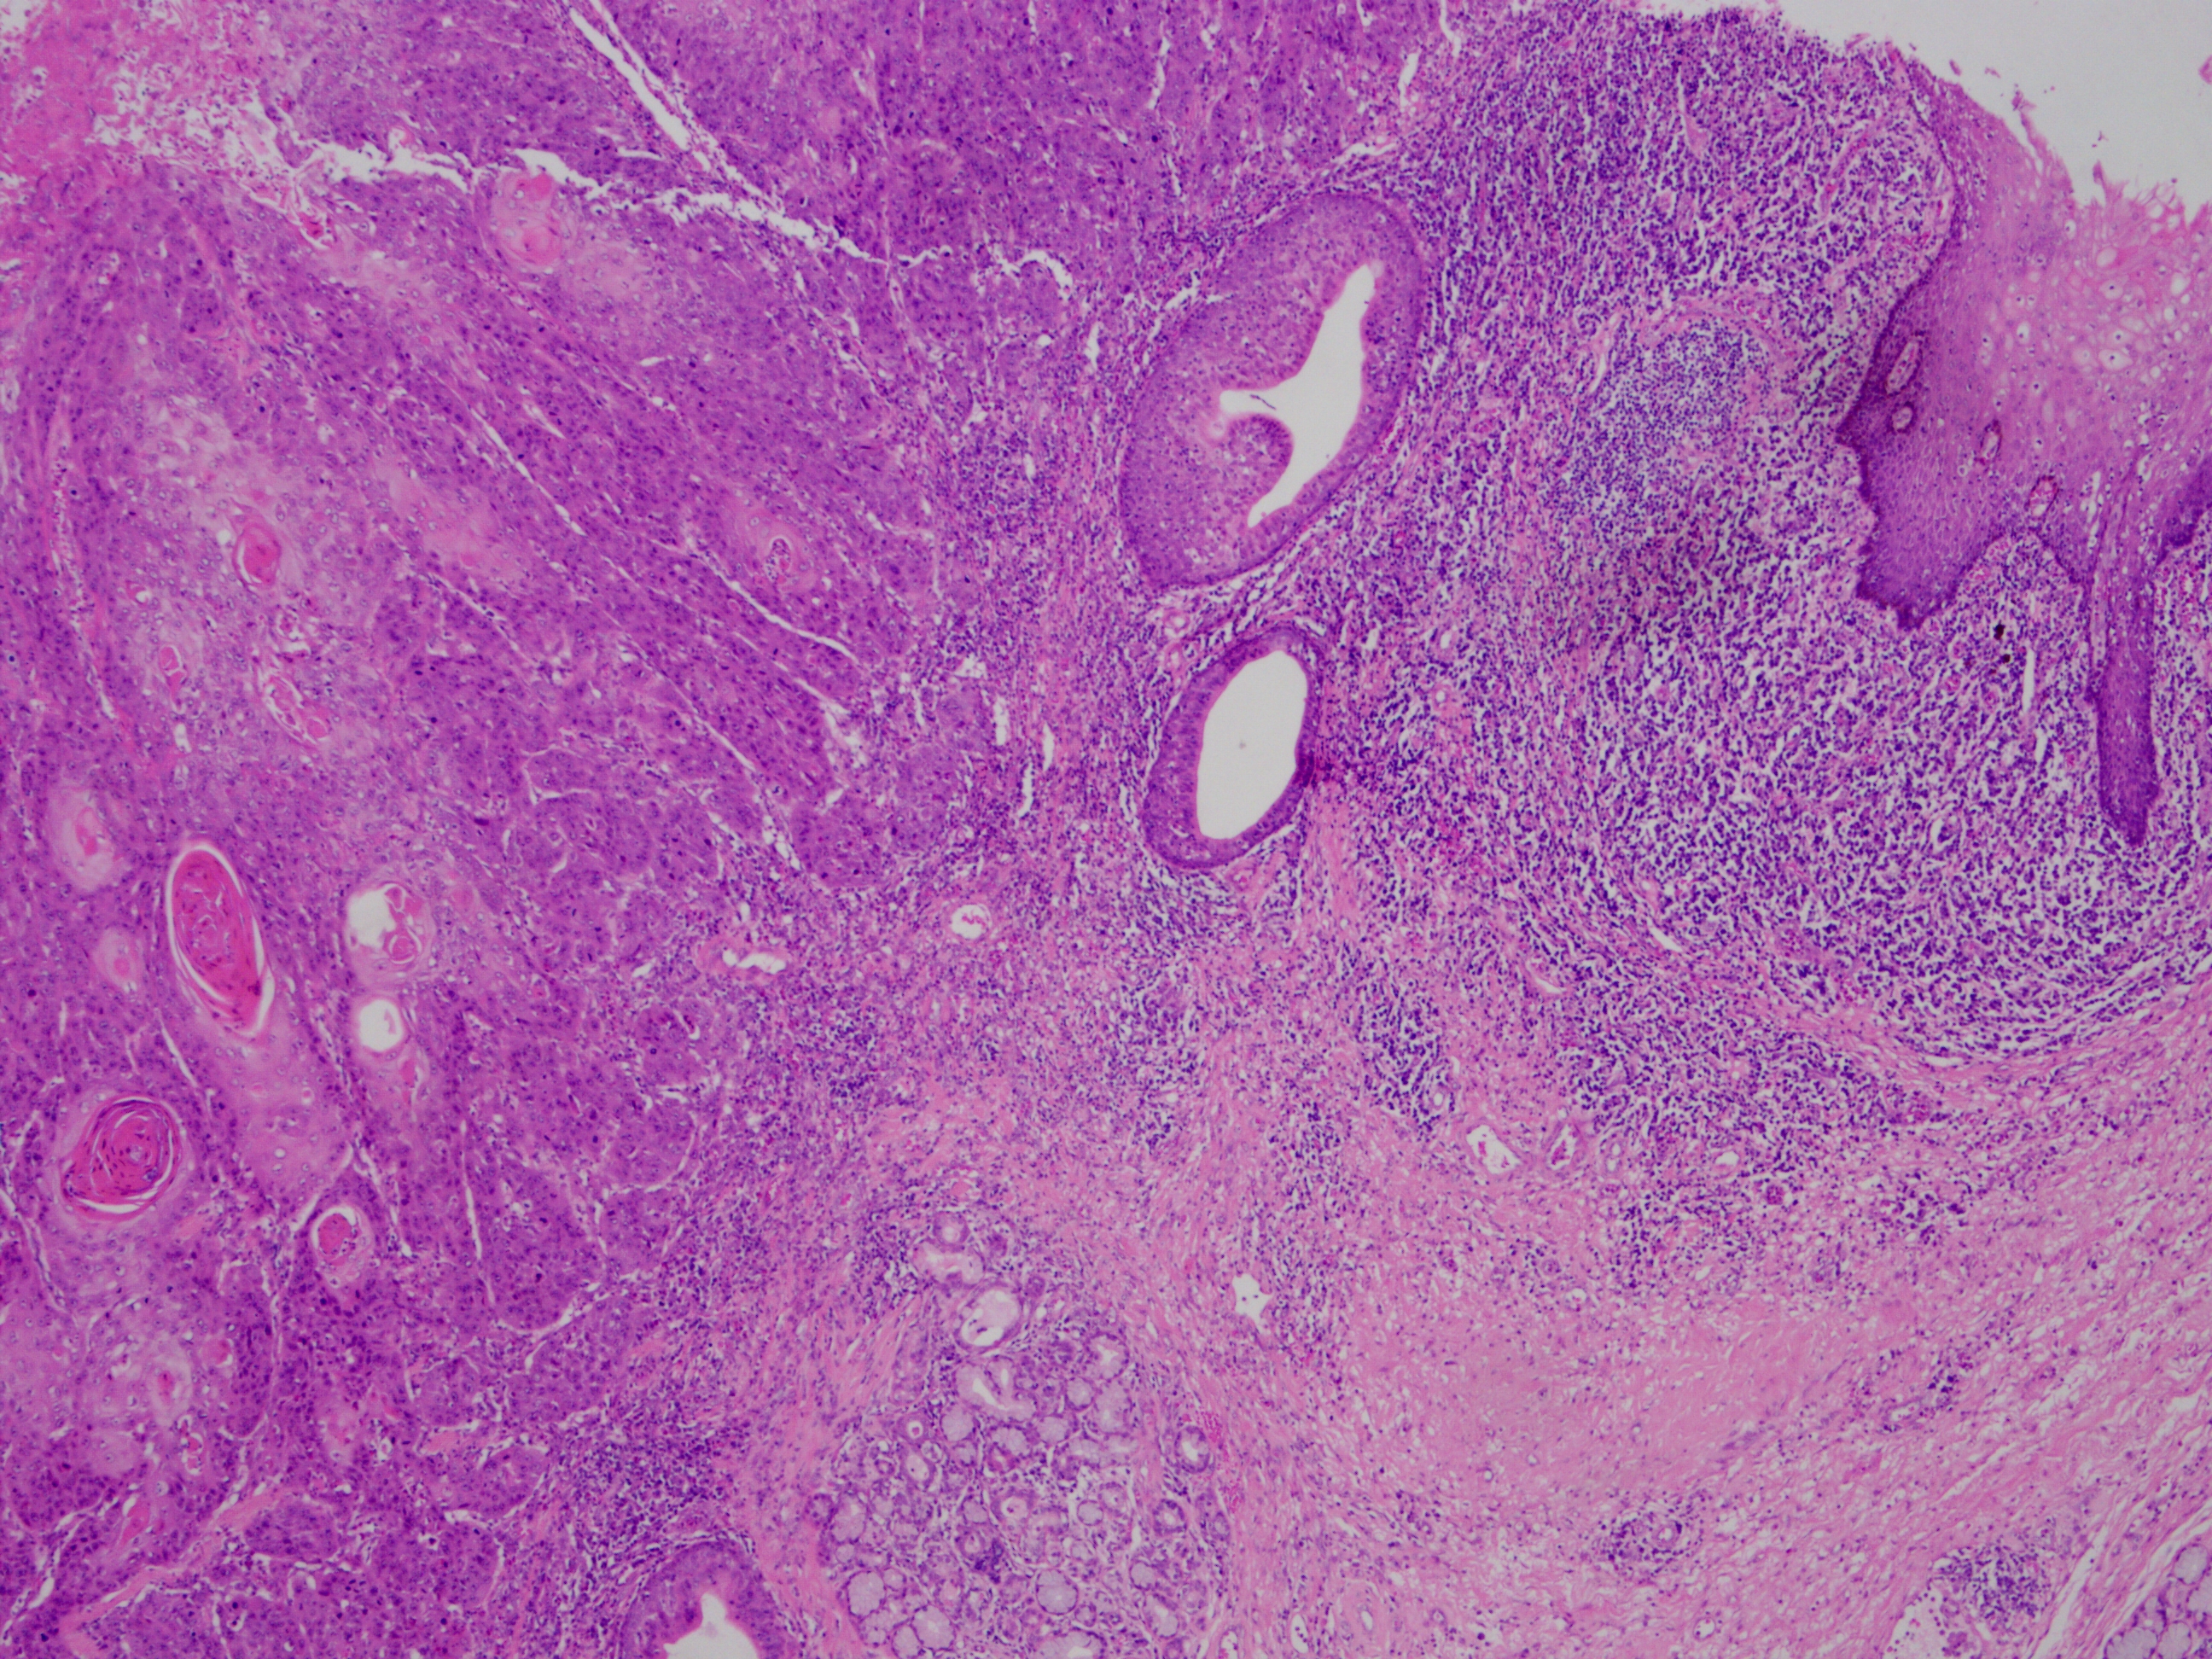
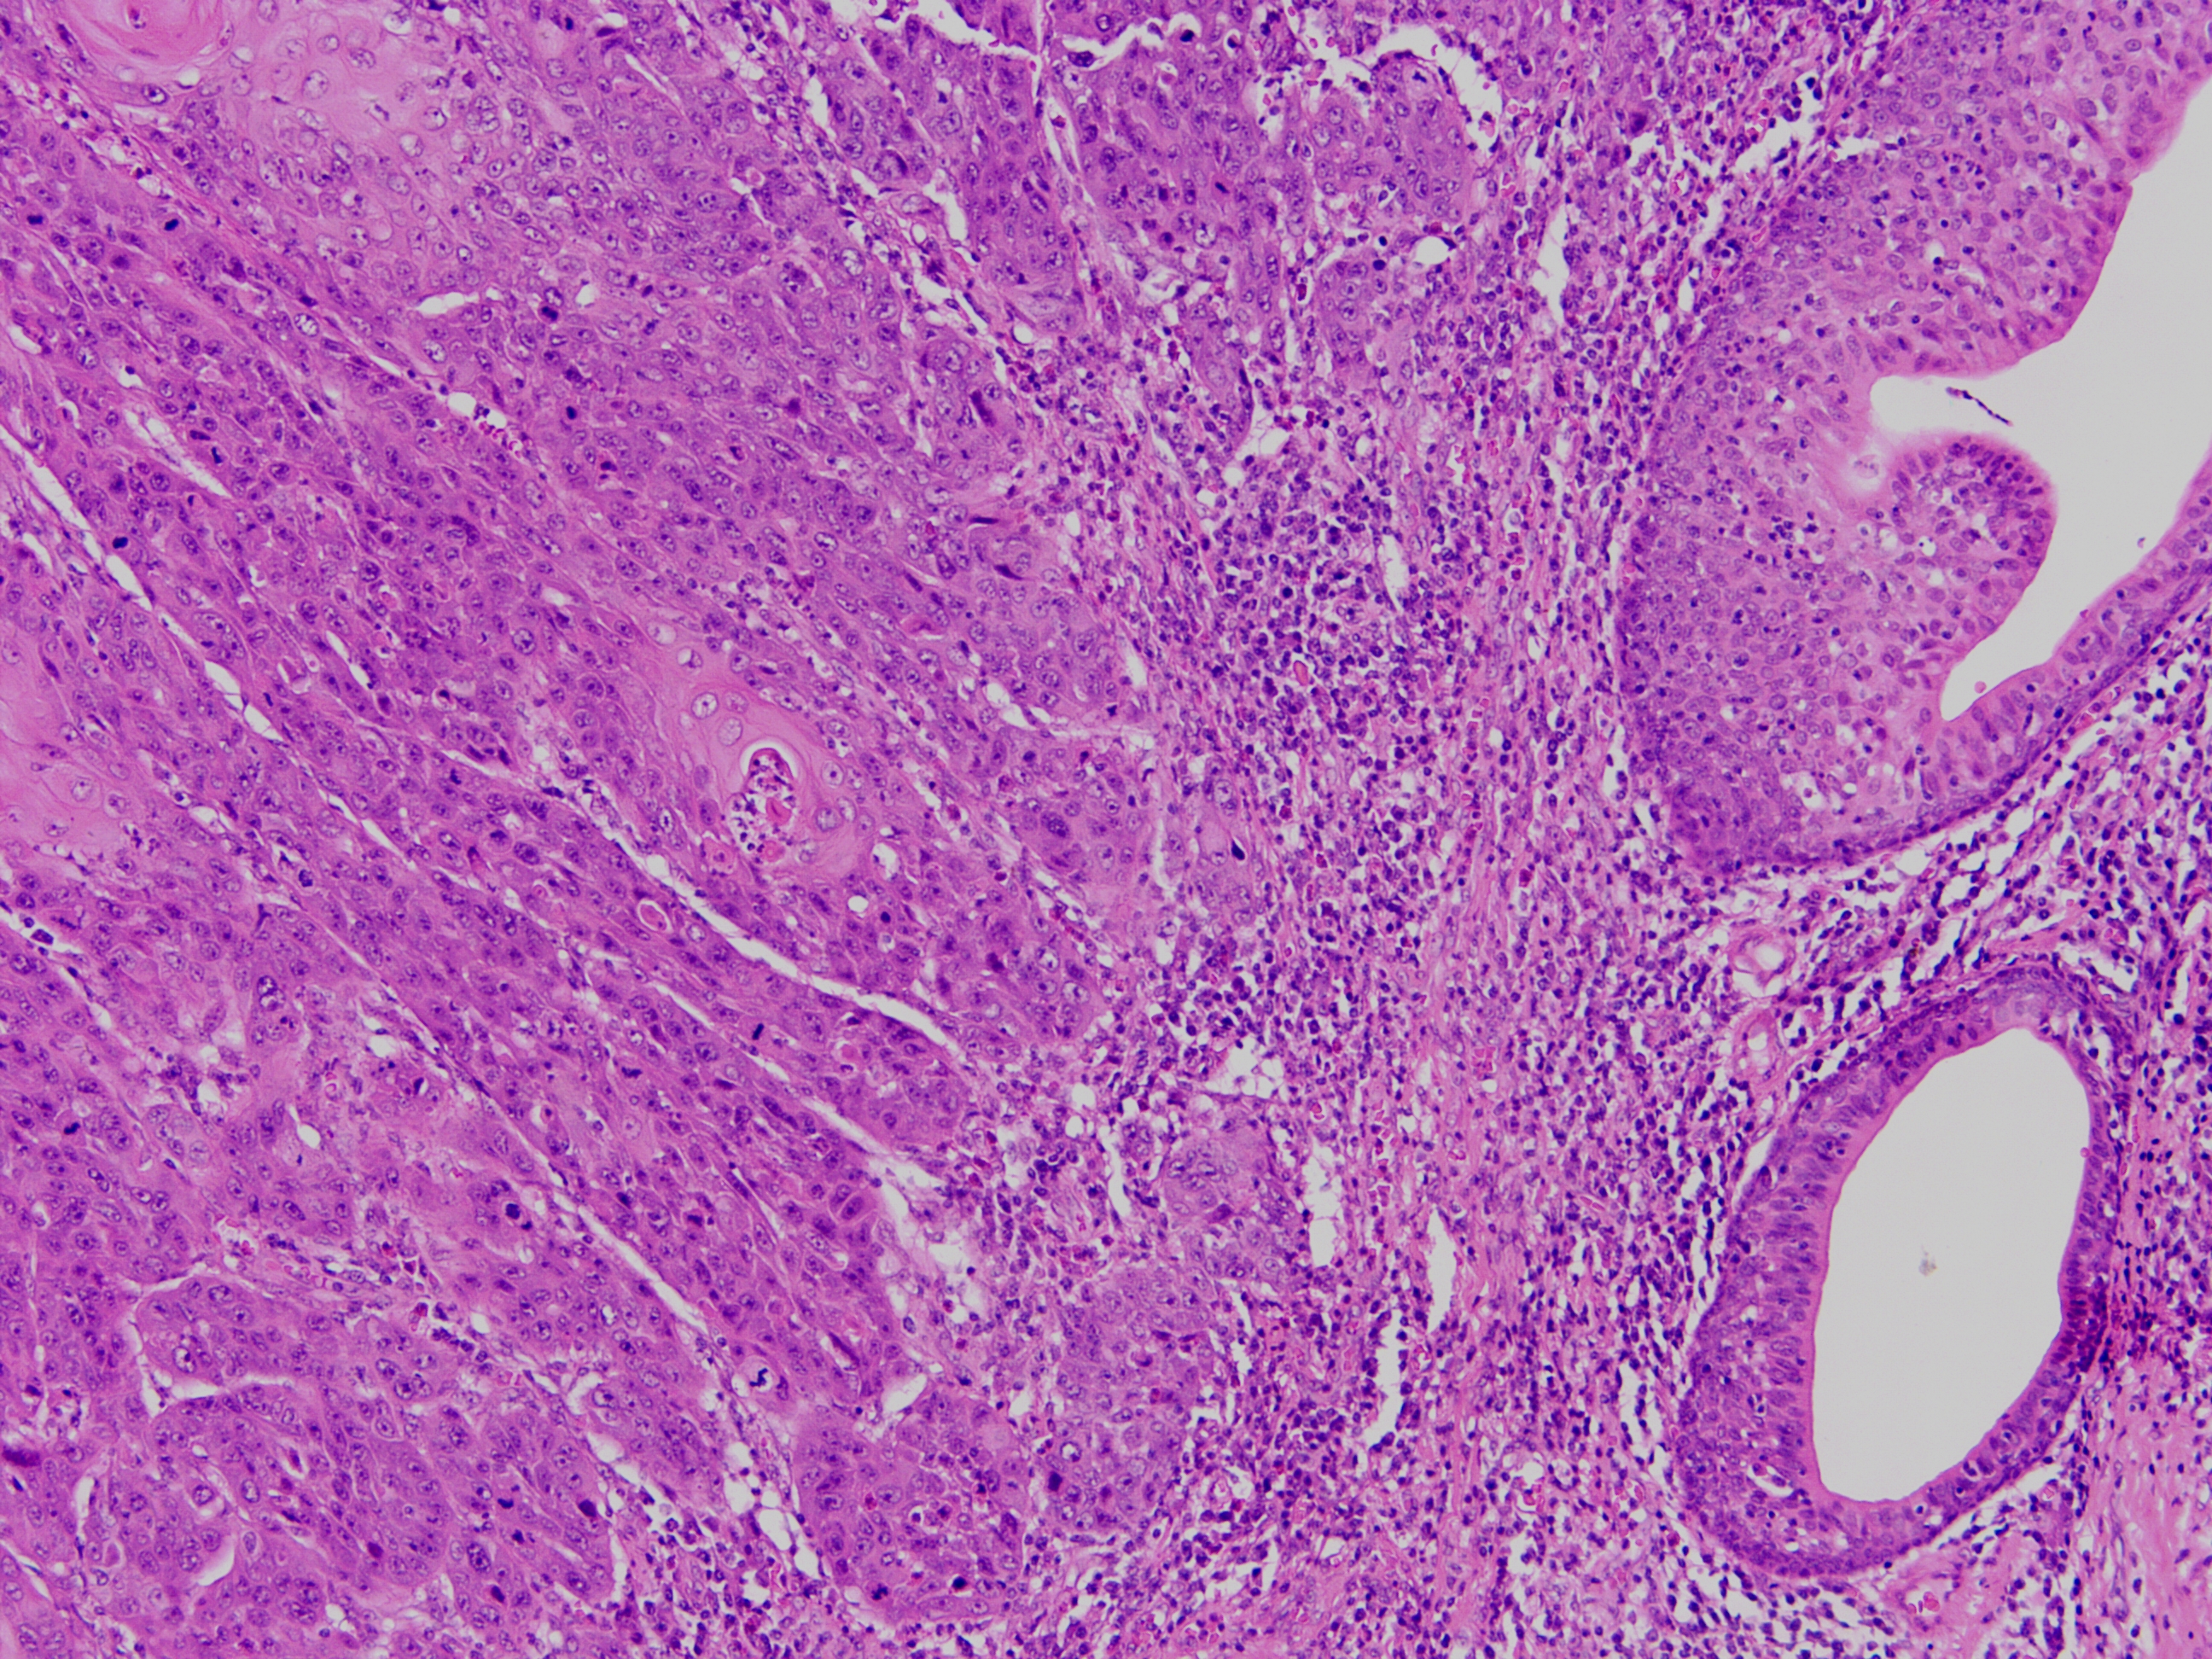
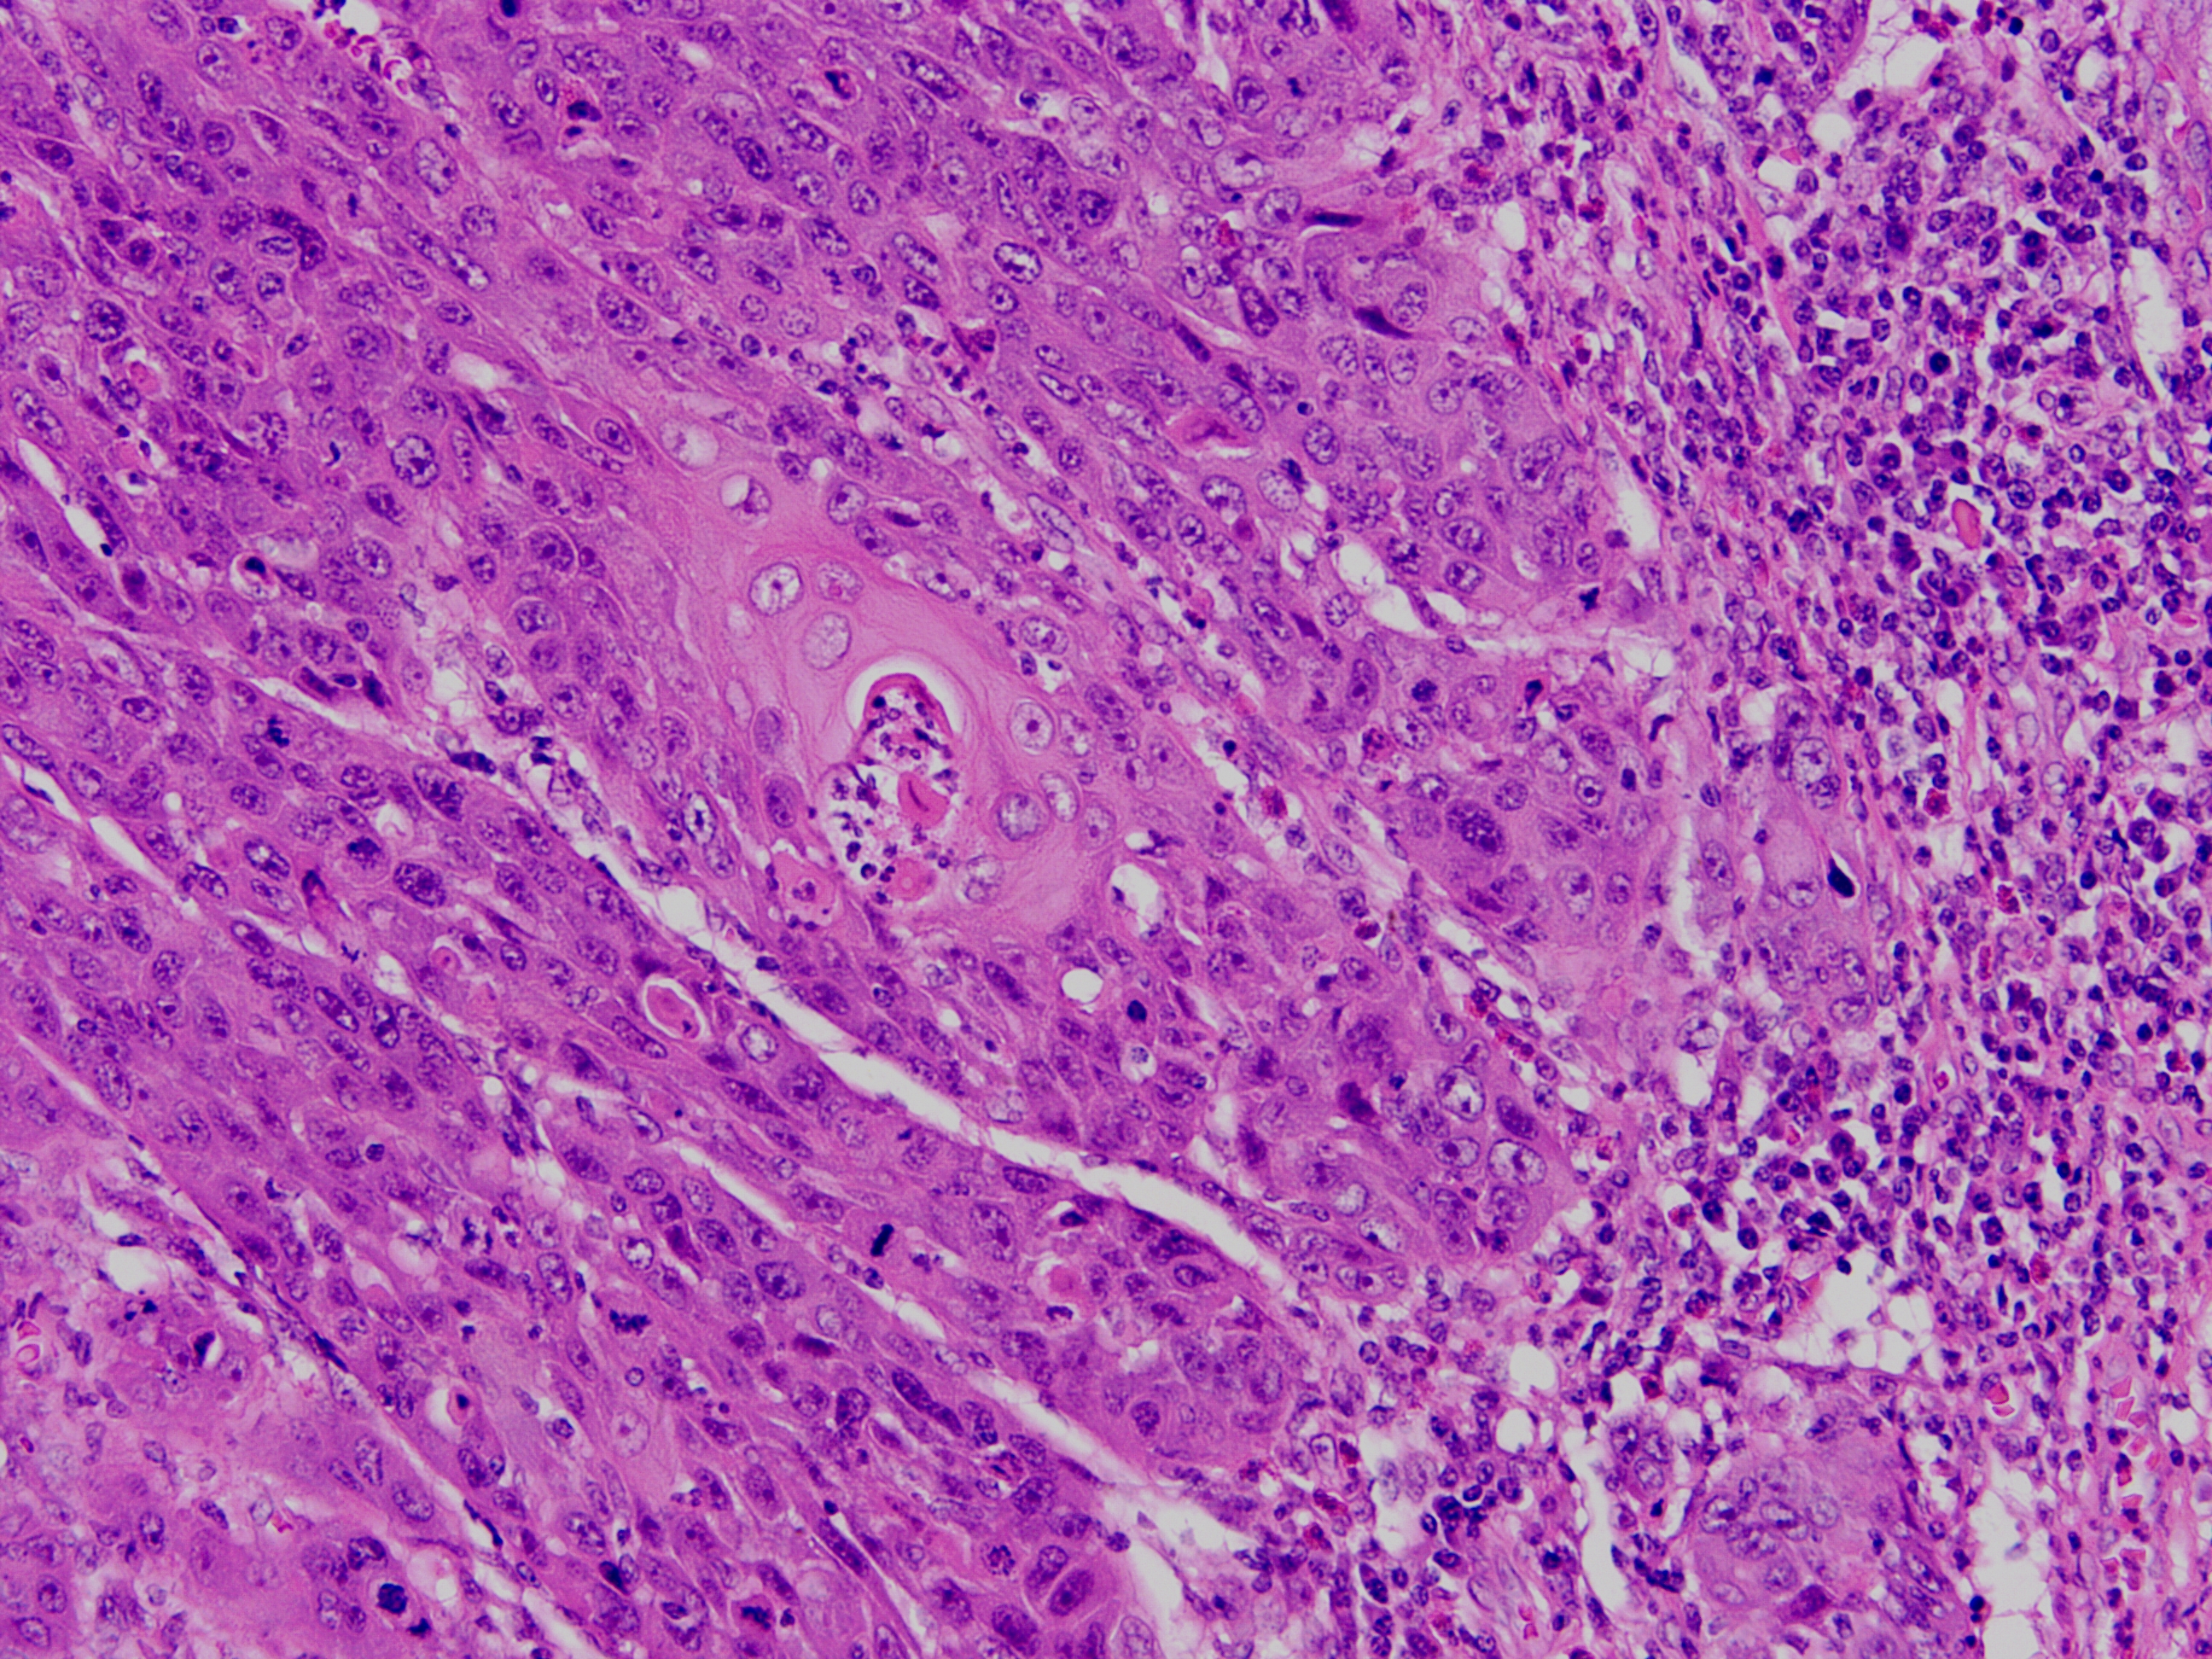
Light microscopy, hematoxylin and eosin stain, tissue from the oropharynx or palate. In view is the tumor using 4x, 10x and 20x objectives, in that order.
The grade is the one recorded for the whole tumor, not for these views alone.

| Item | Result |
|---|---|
| Diagnosis | squamous cell carcinoma |
| Tumor differentiation | moderately differentiated |